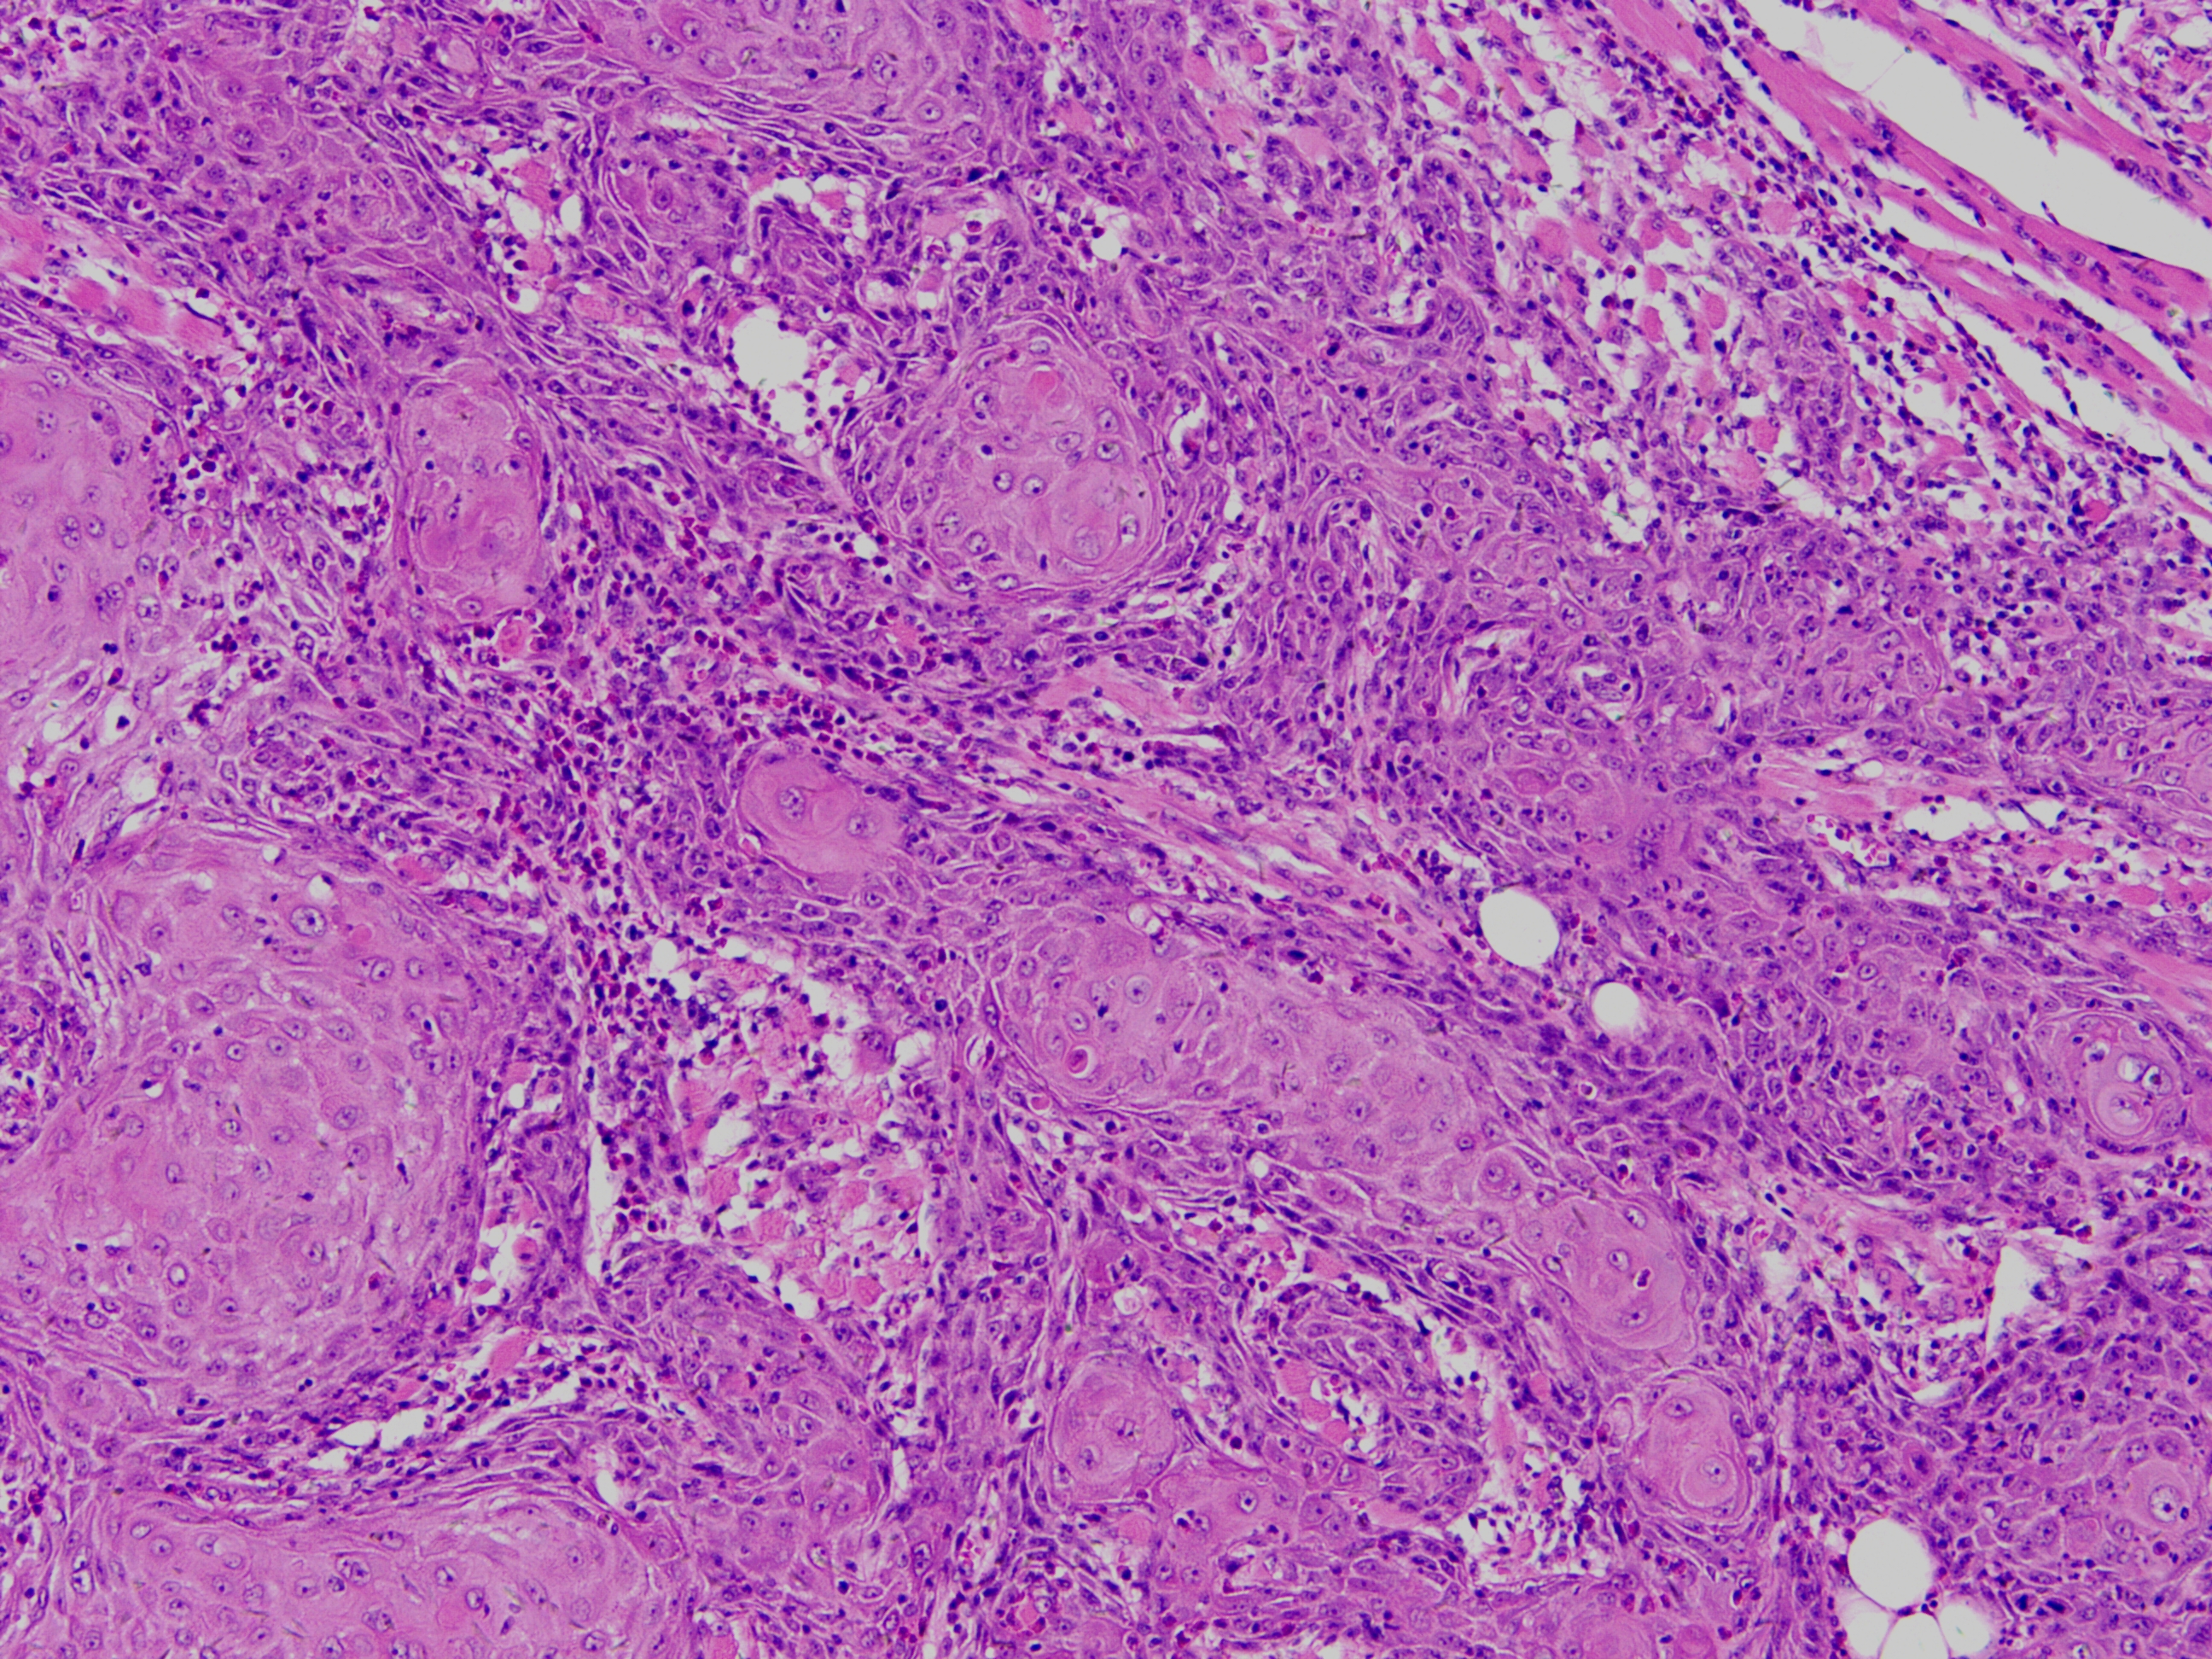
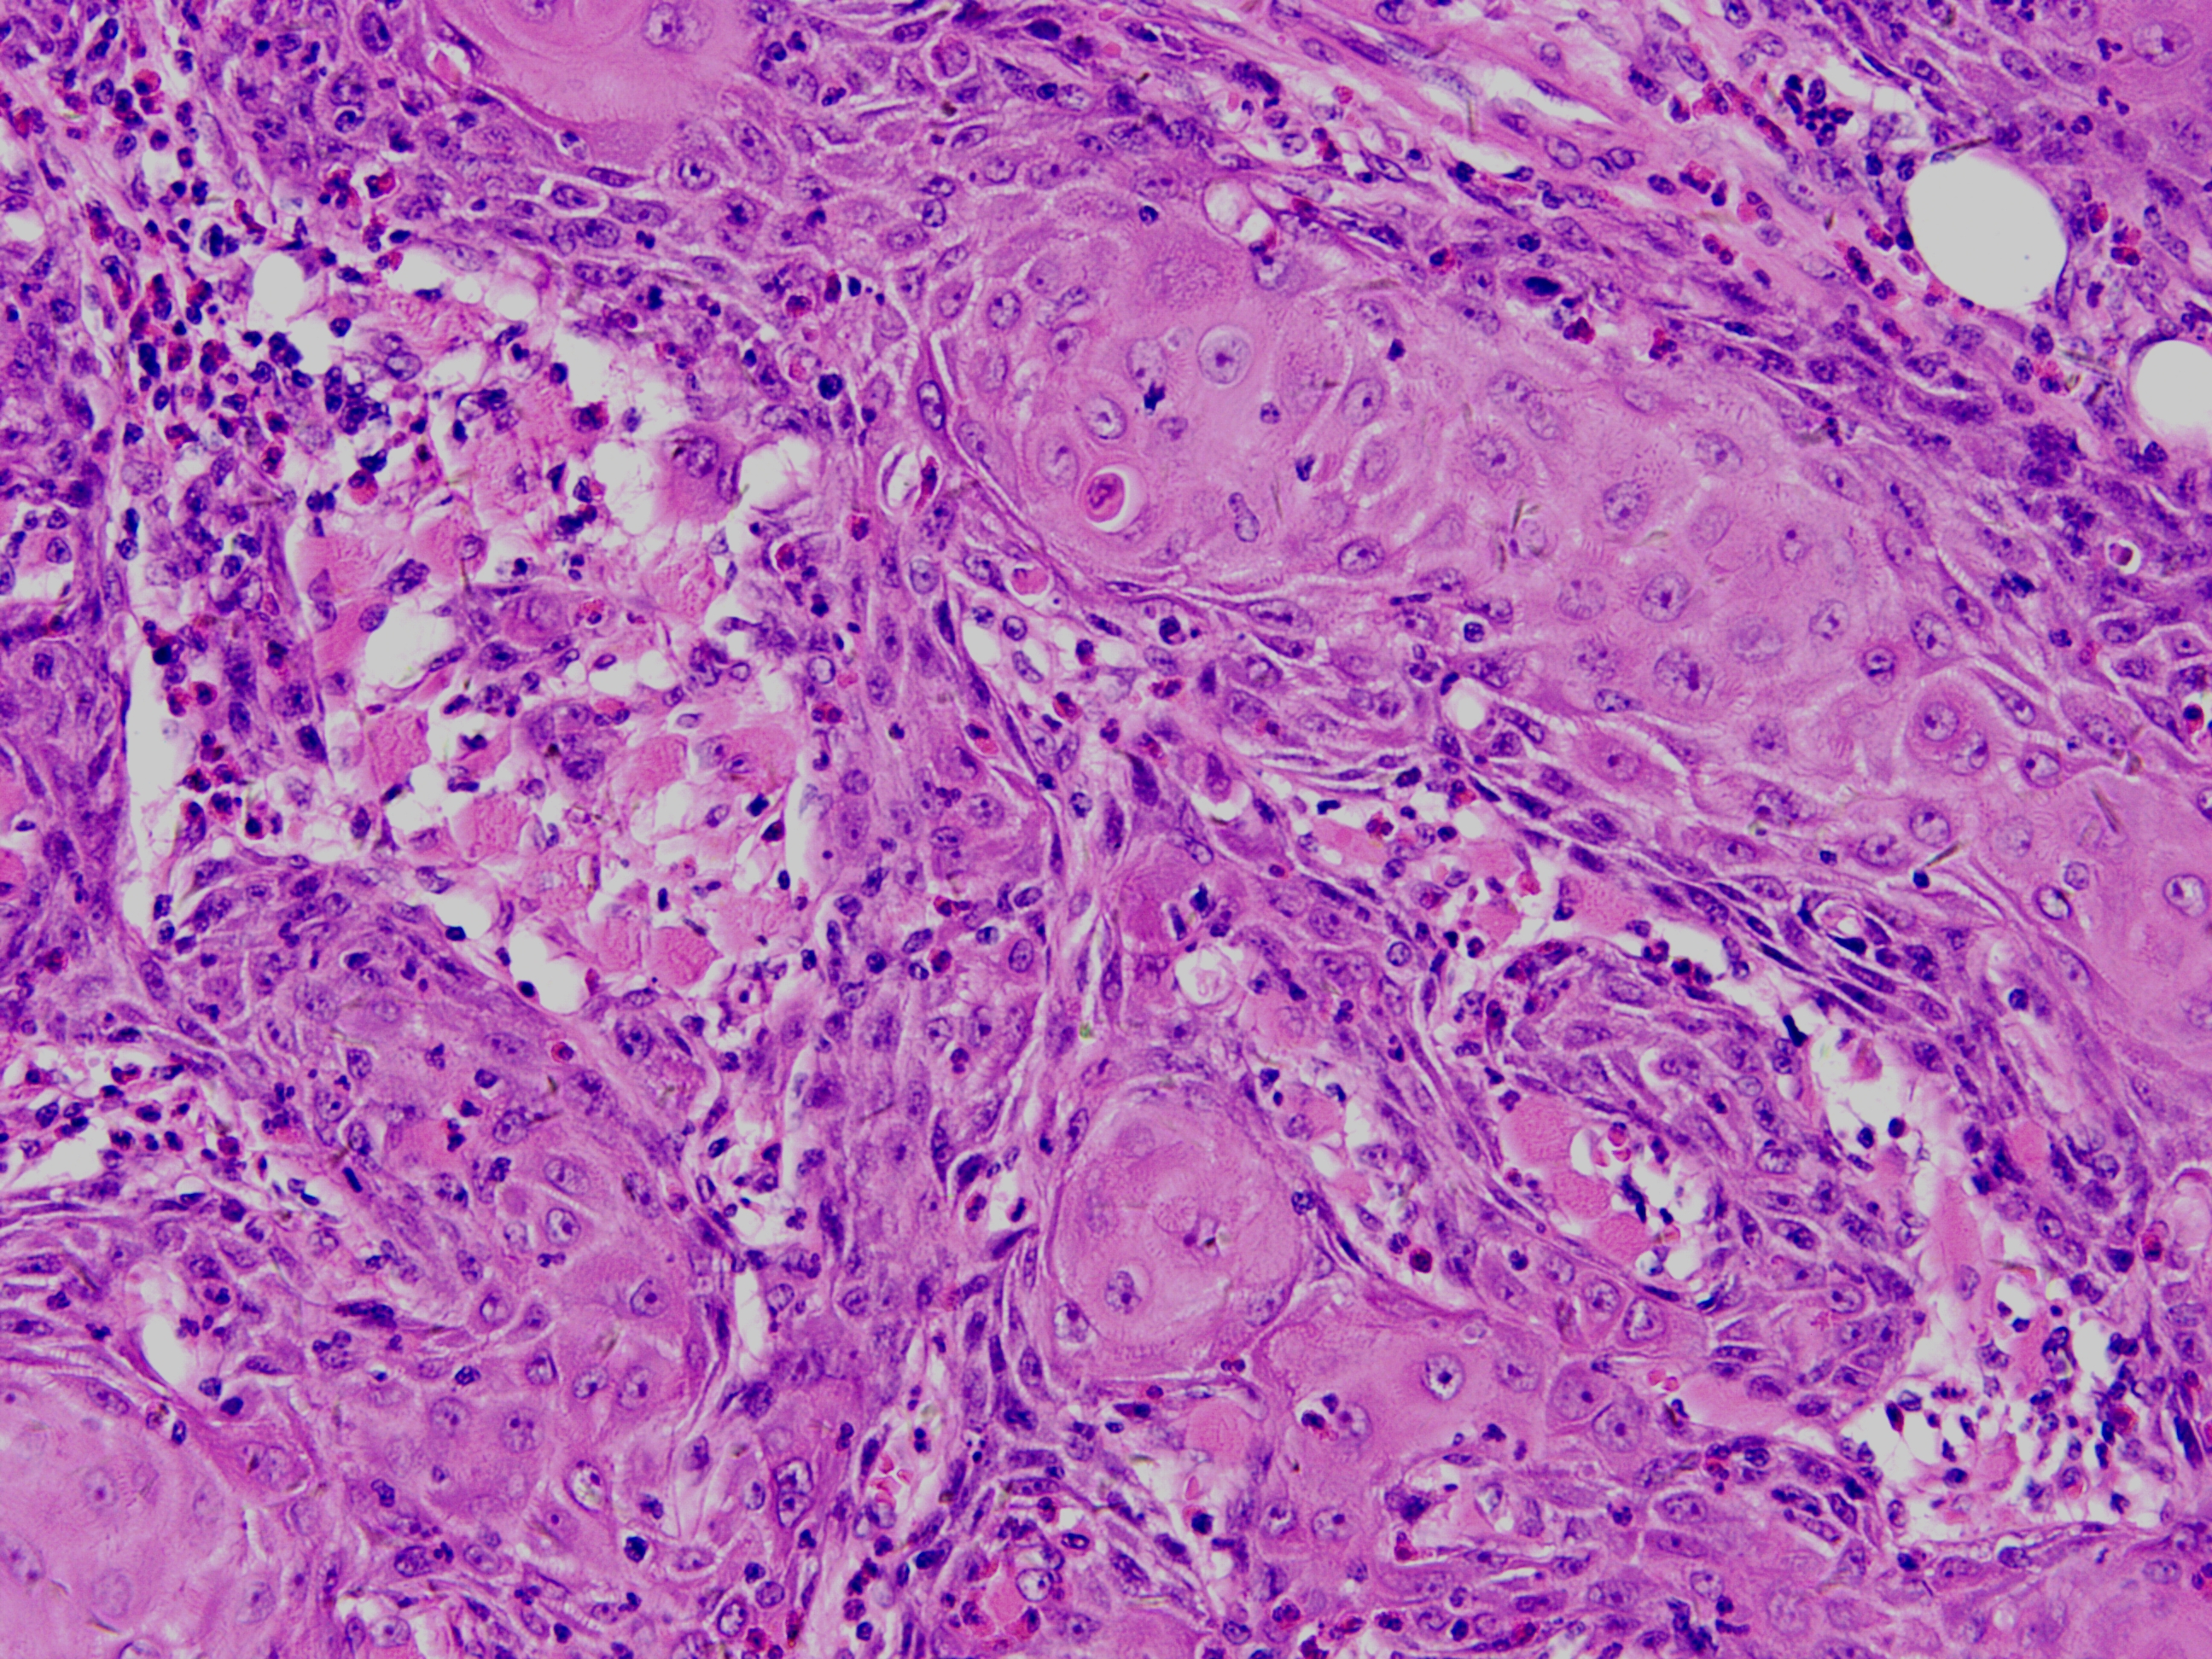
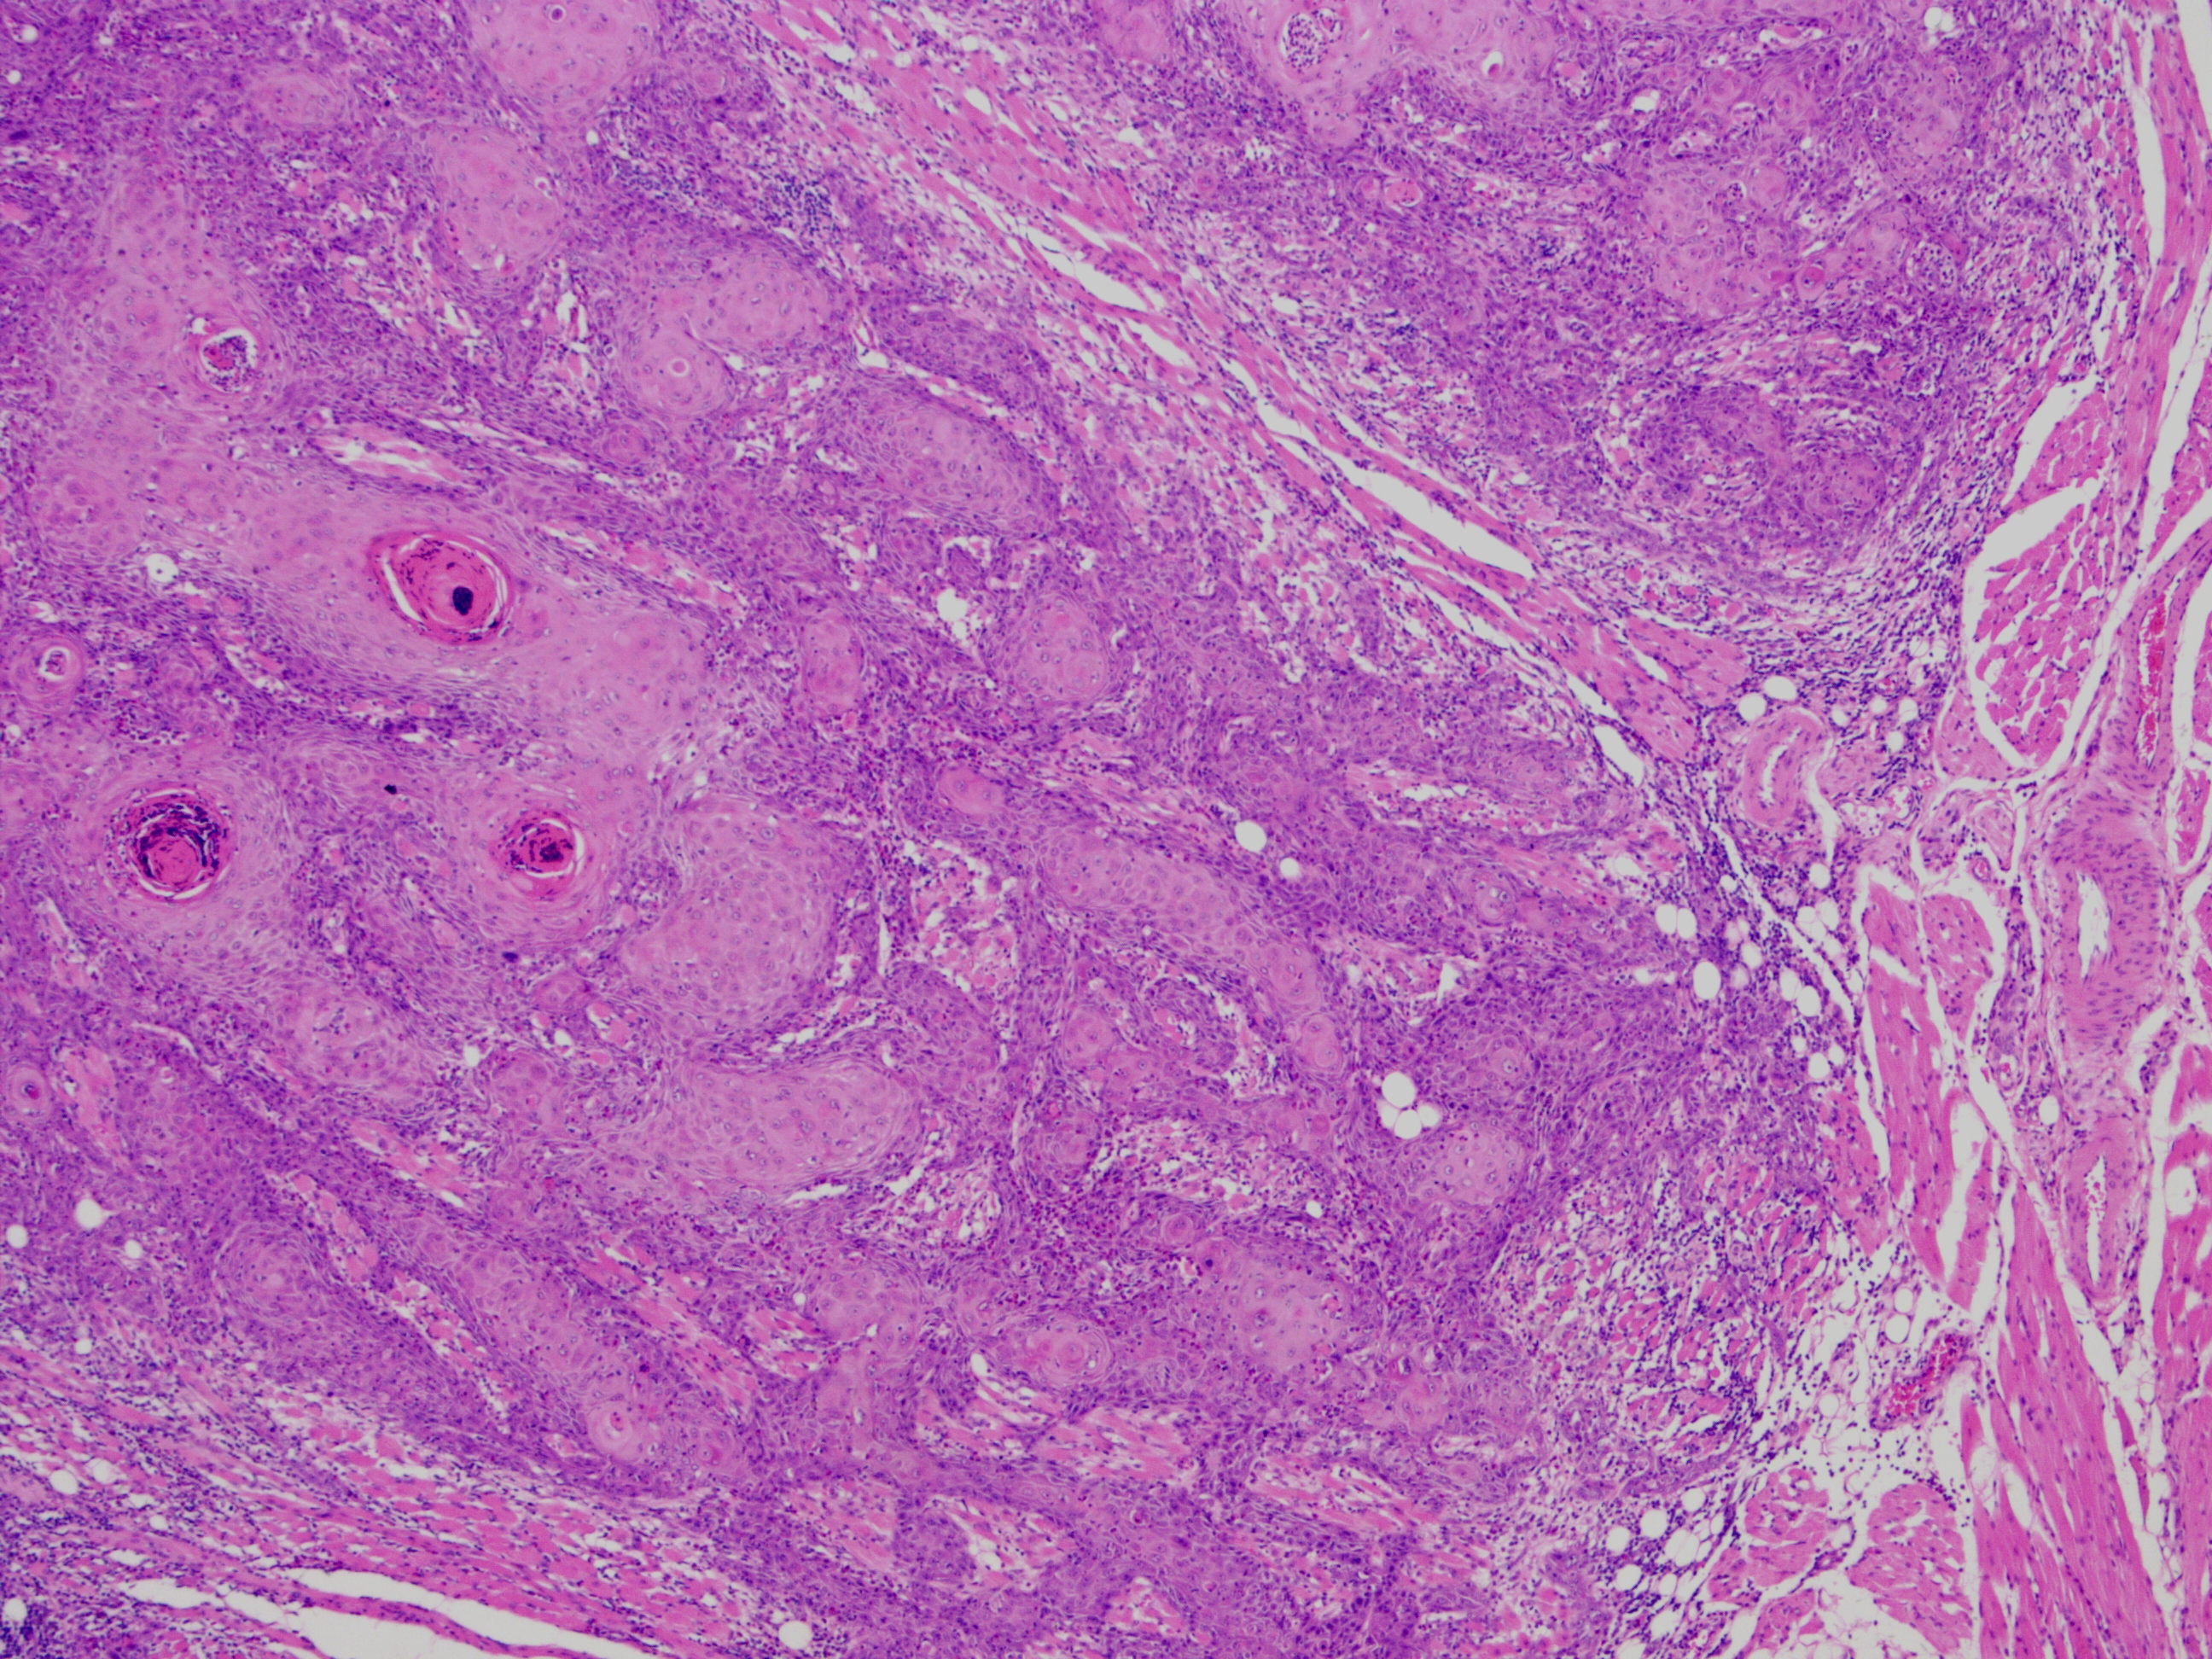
H&E section from the tongue showing the core of the tumor at original magnifications of x100, x200 and x40, in that order.
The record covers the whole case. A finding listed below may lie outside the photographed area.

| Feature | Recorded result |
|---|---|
| Diagnosis | oral squamous cell carcinoma |
| Tumor differentiation | moderately differentiated |
| Vascular invasion | none recorded |
| Perineural invasion (PNI) | none recorded |
| Regional lymph node metastasis | none recorded |
| Surgical margin | clear of tumor |